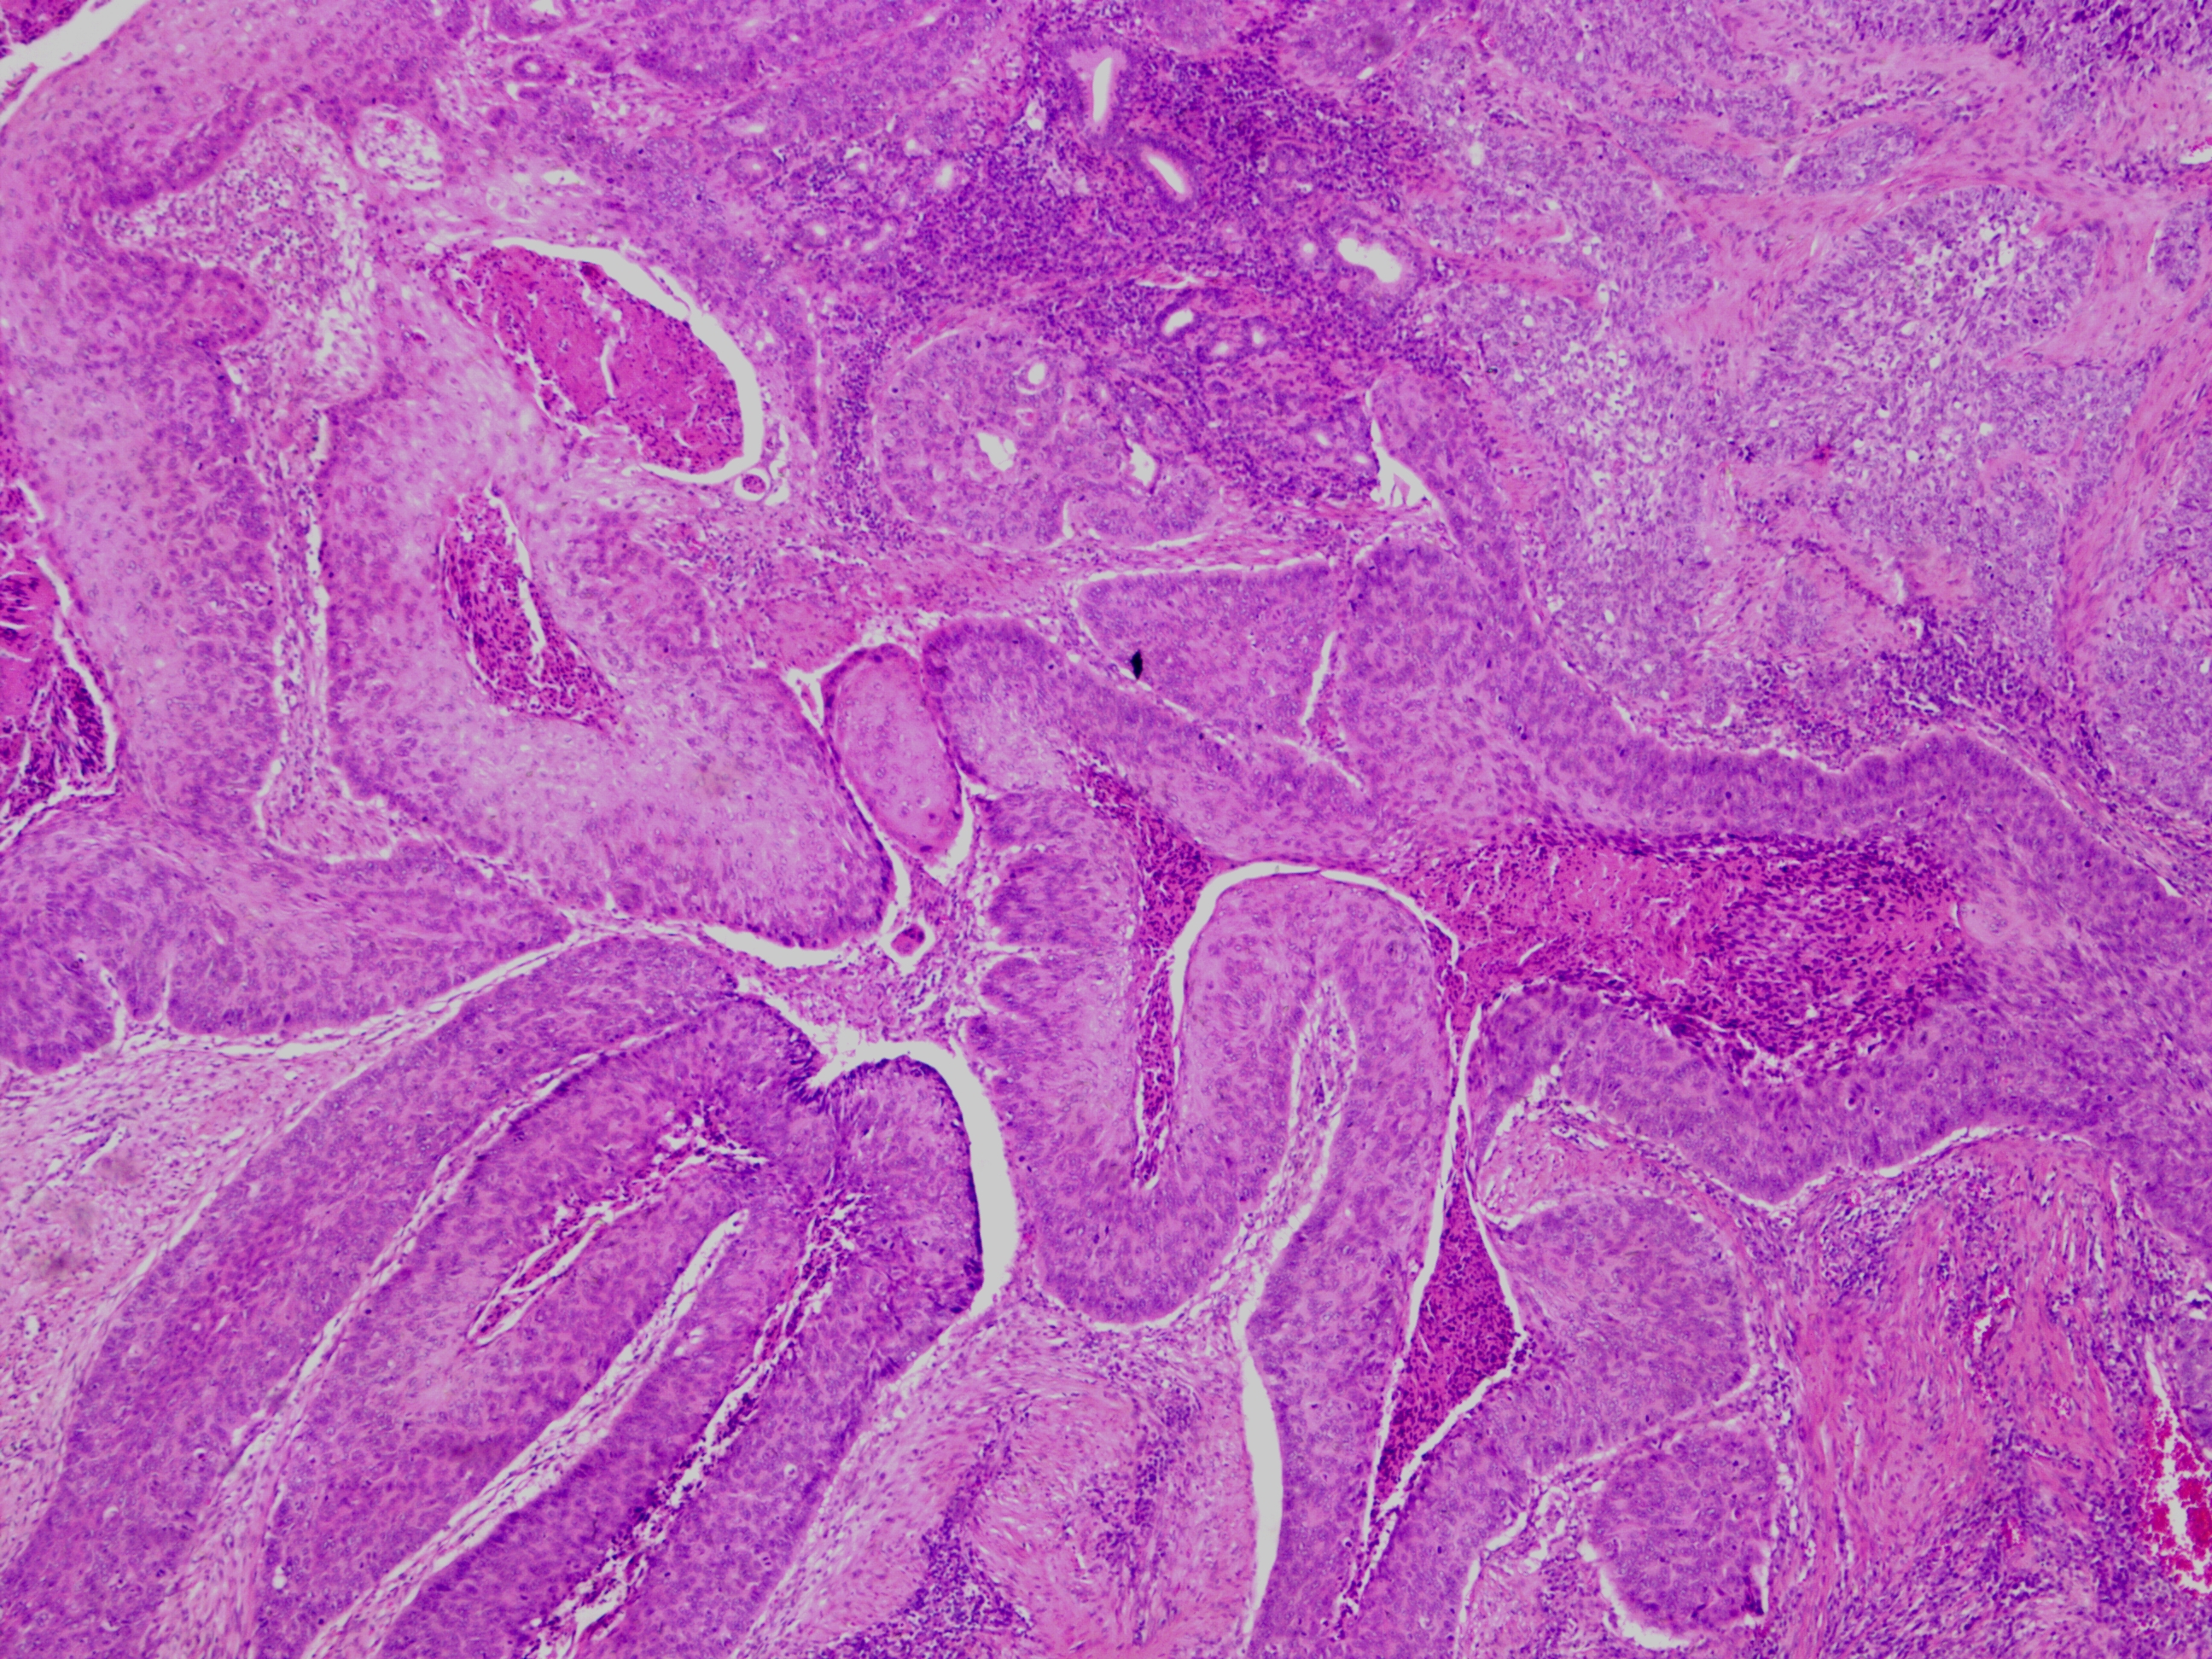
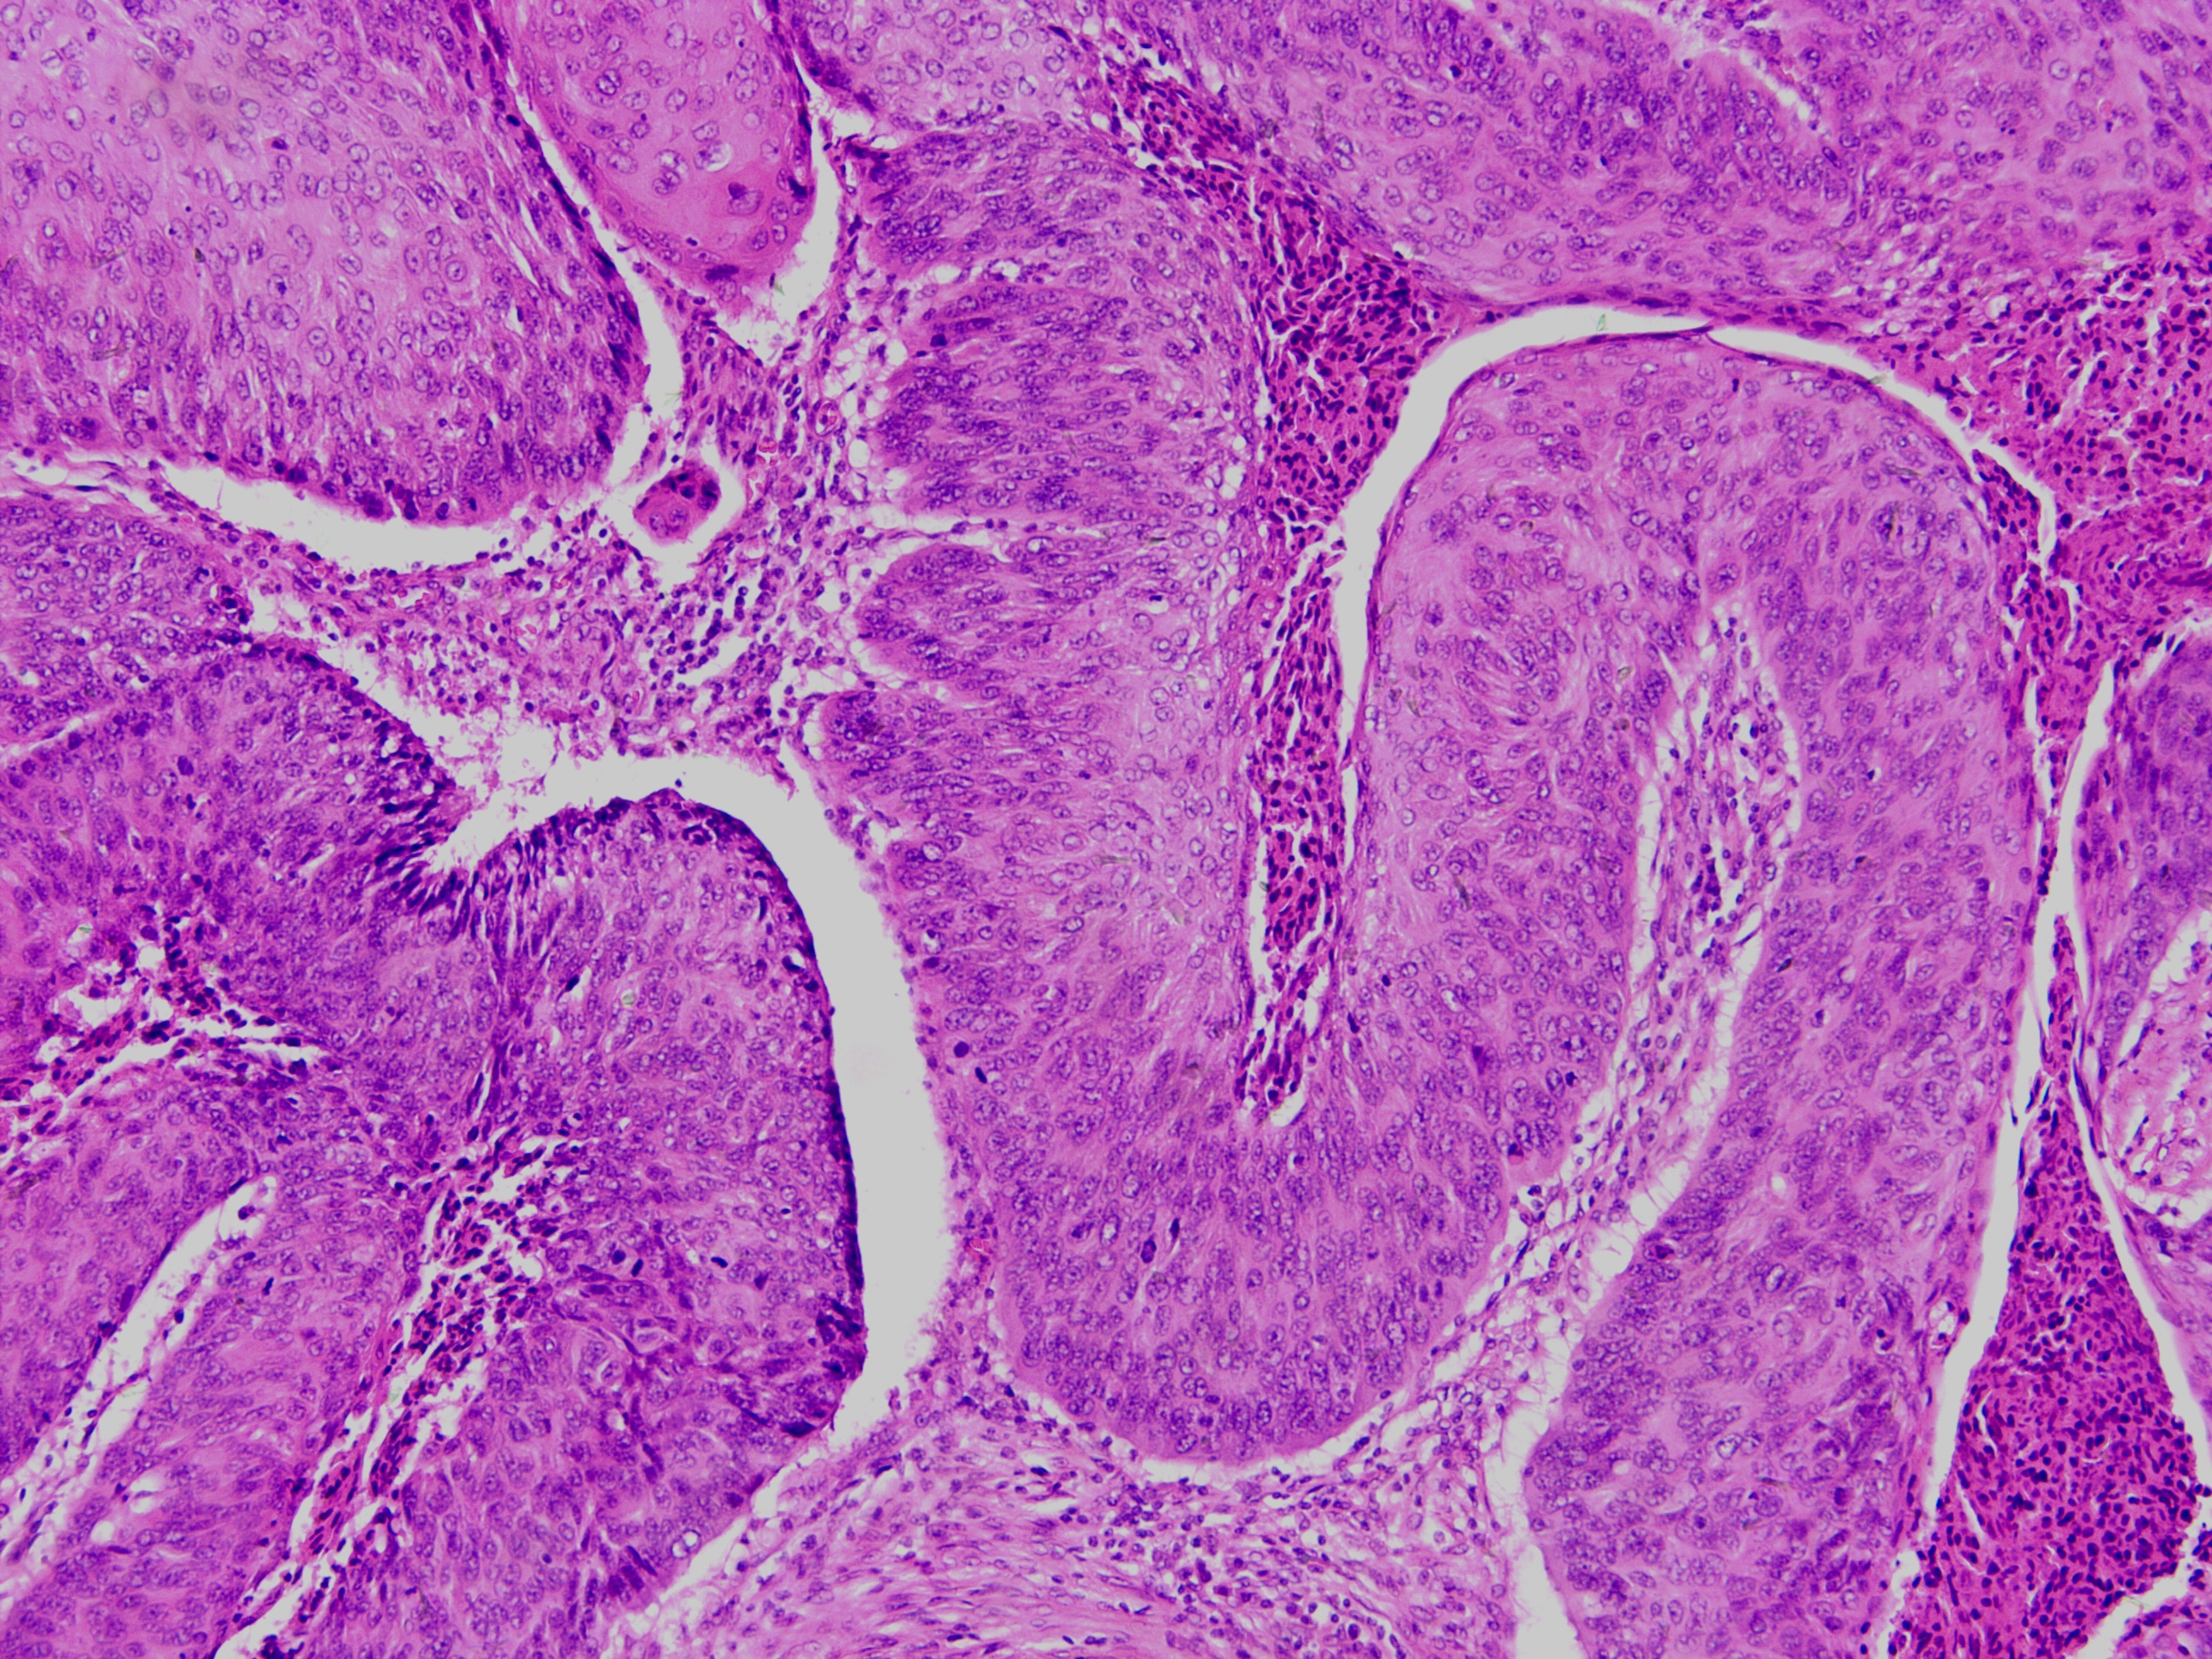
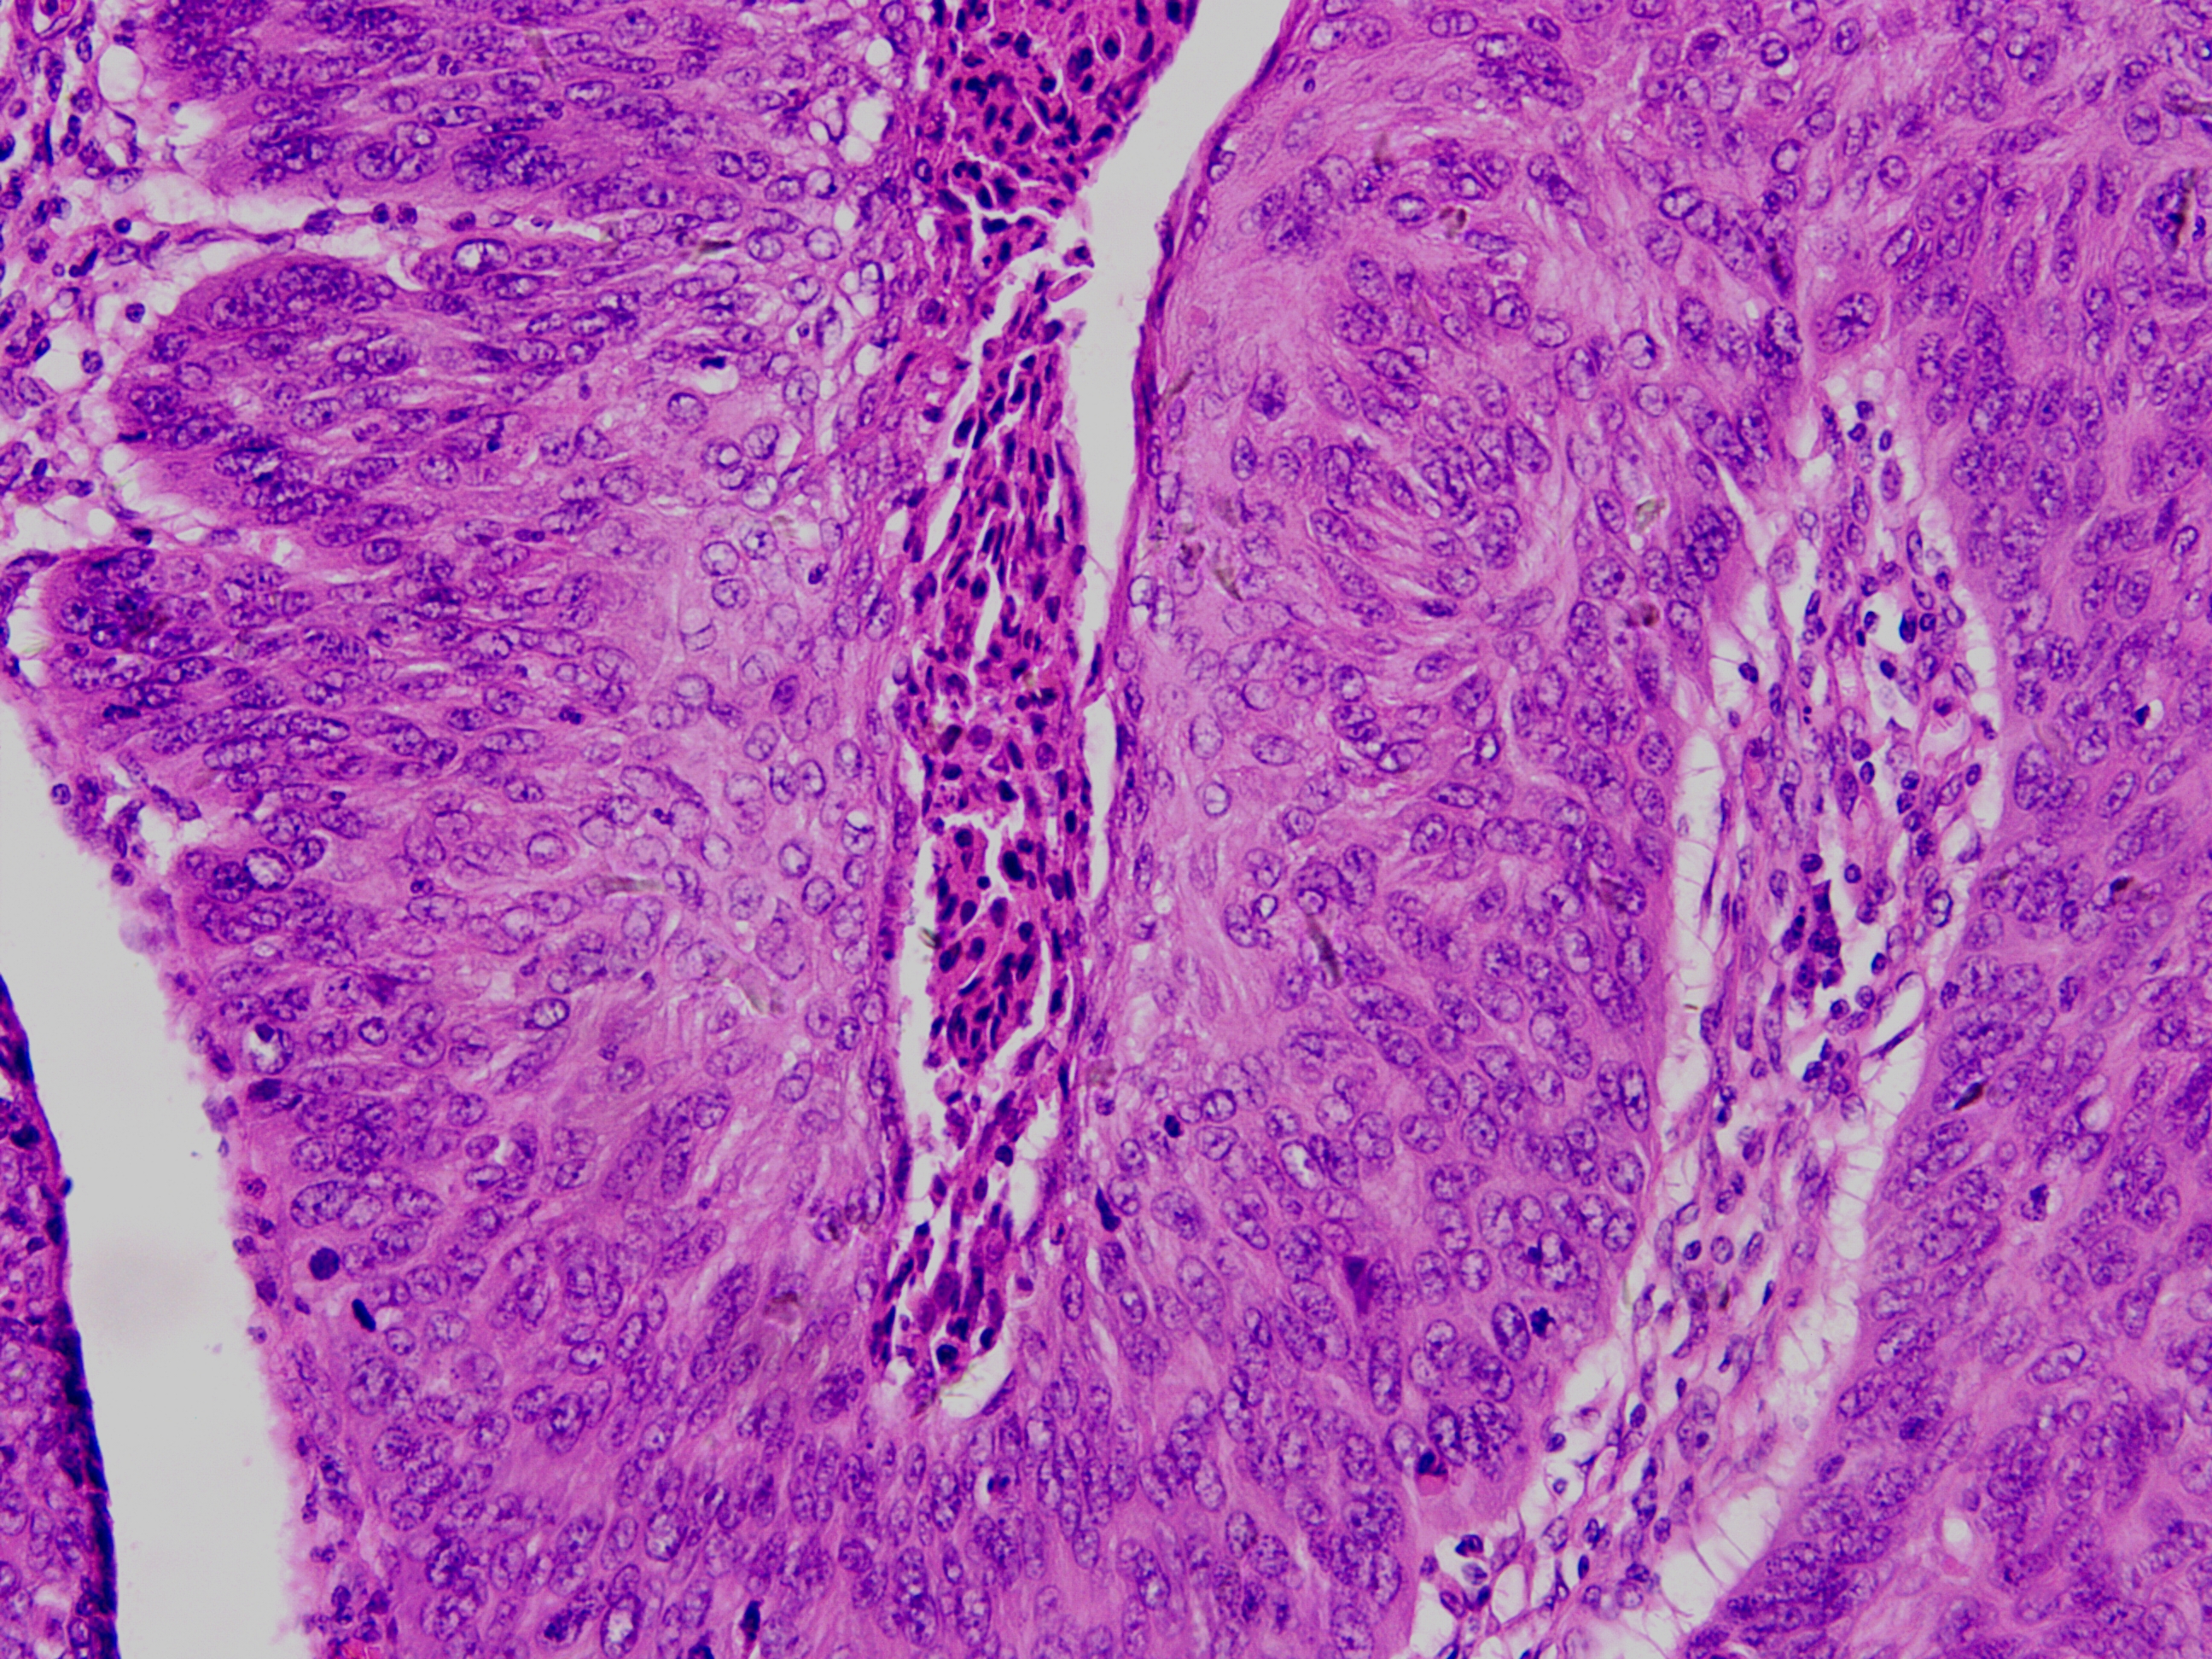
H&E-stained tissue from a patient who had surgery for a lesion of the floor of the mouth. The photos show the center of the lesion at total magnifications of 40×, 100× and 200×, in that order.
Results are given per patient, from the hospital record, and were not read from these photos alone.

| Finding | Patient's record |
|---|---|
| Diagnosis | oral squamous cell carcinoma |
| Histologic grade | moderately differentiated |
| Intravascular tumor emboli | not recorded |
| Perineural invasion (PNI) | not recorded |
| Lymph node metastasis | not recorded |
| Surgical margin | negative |